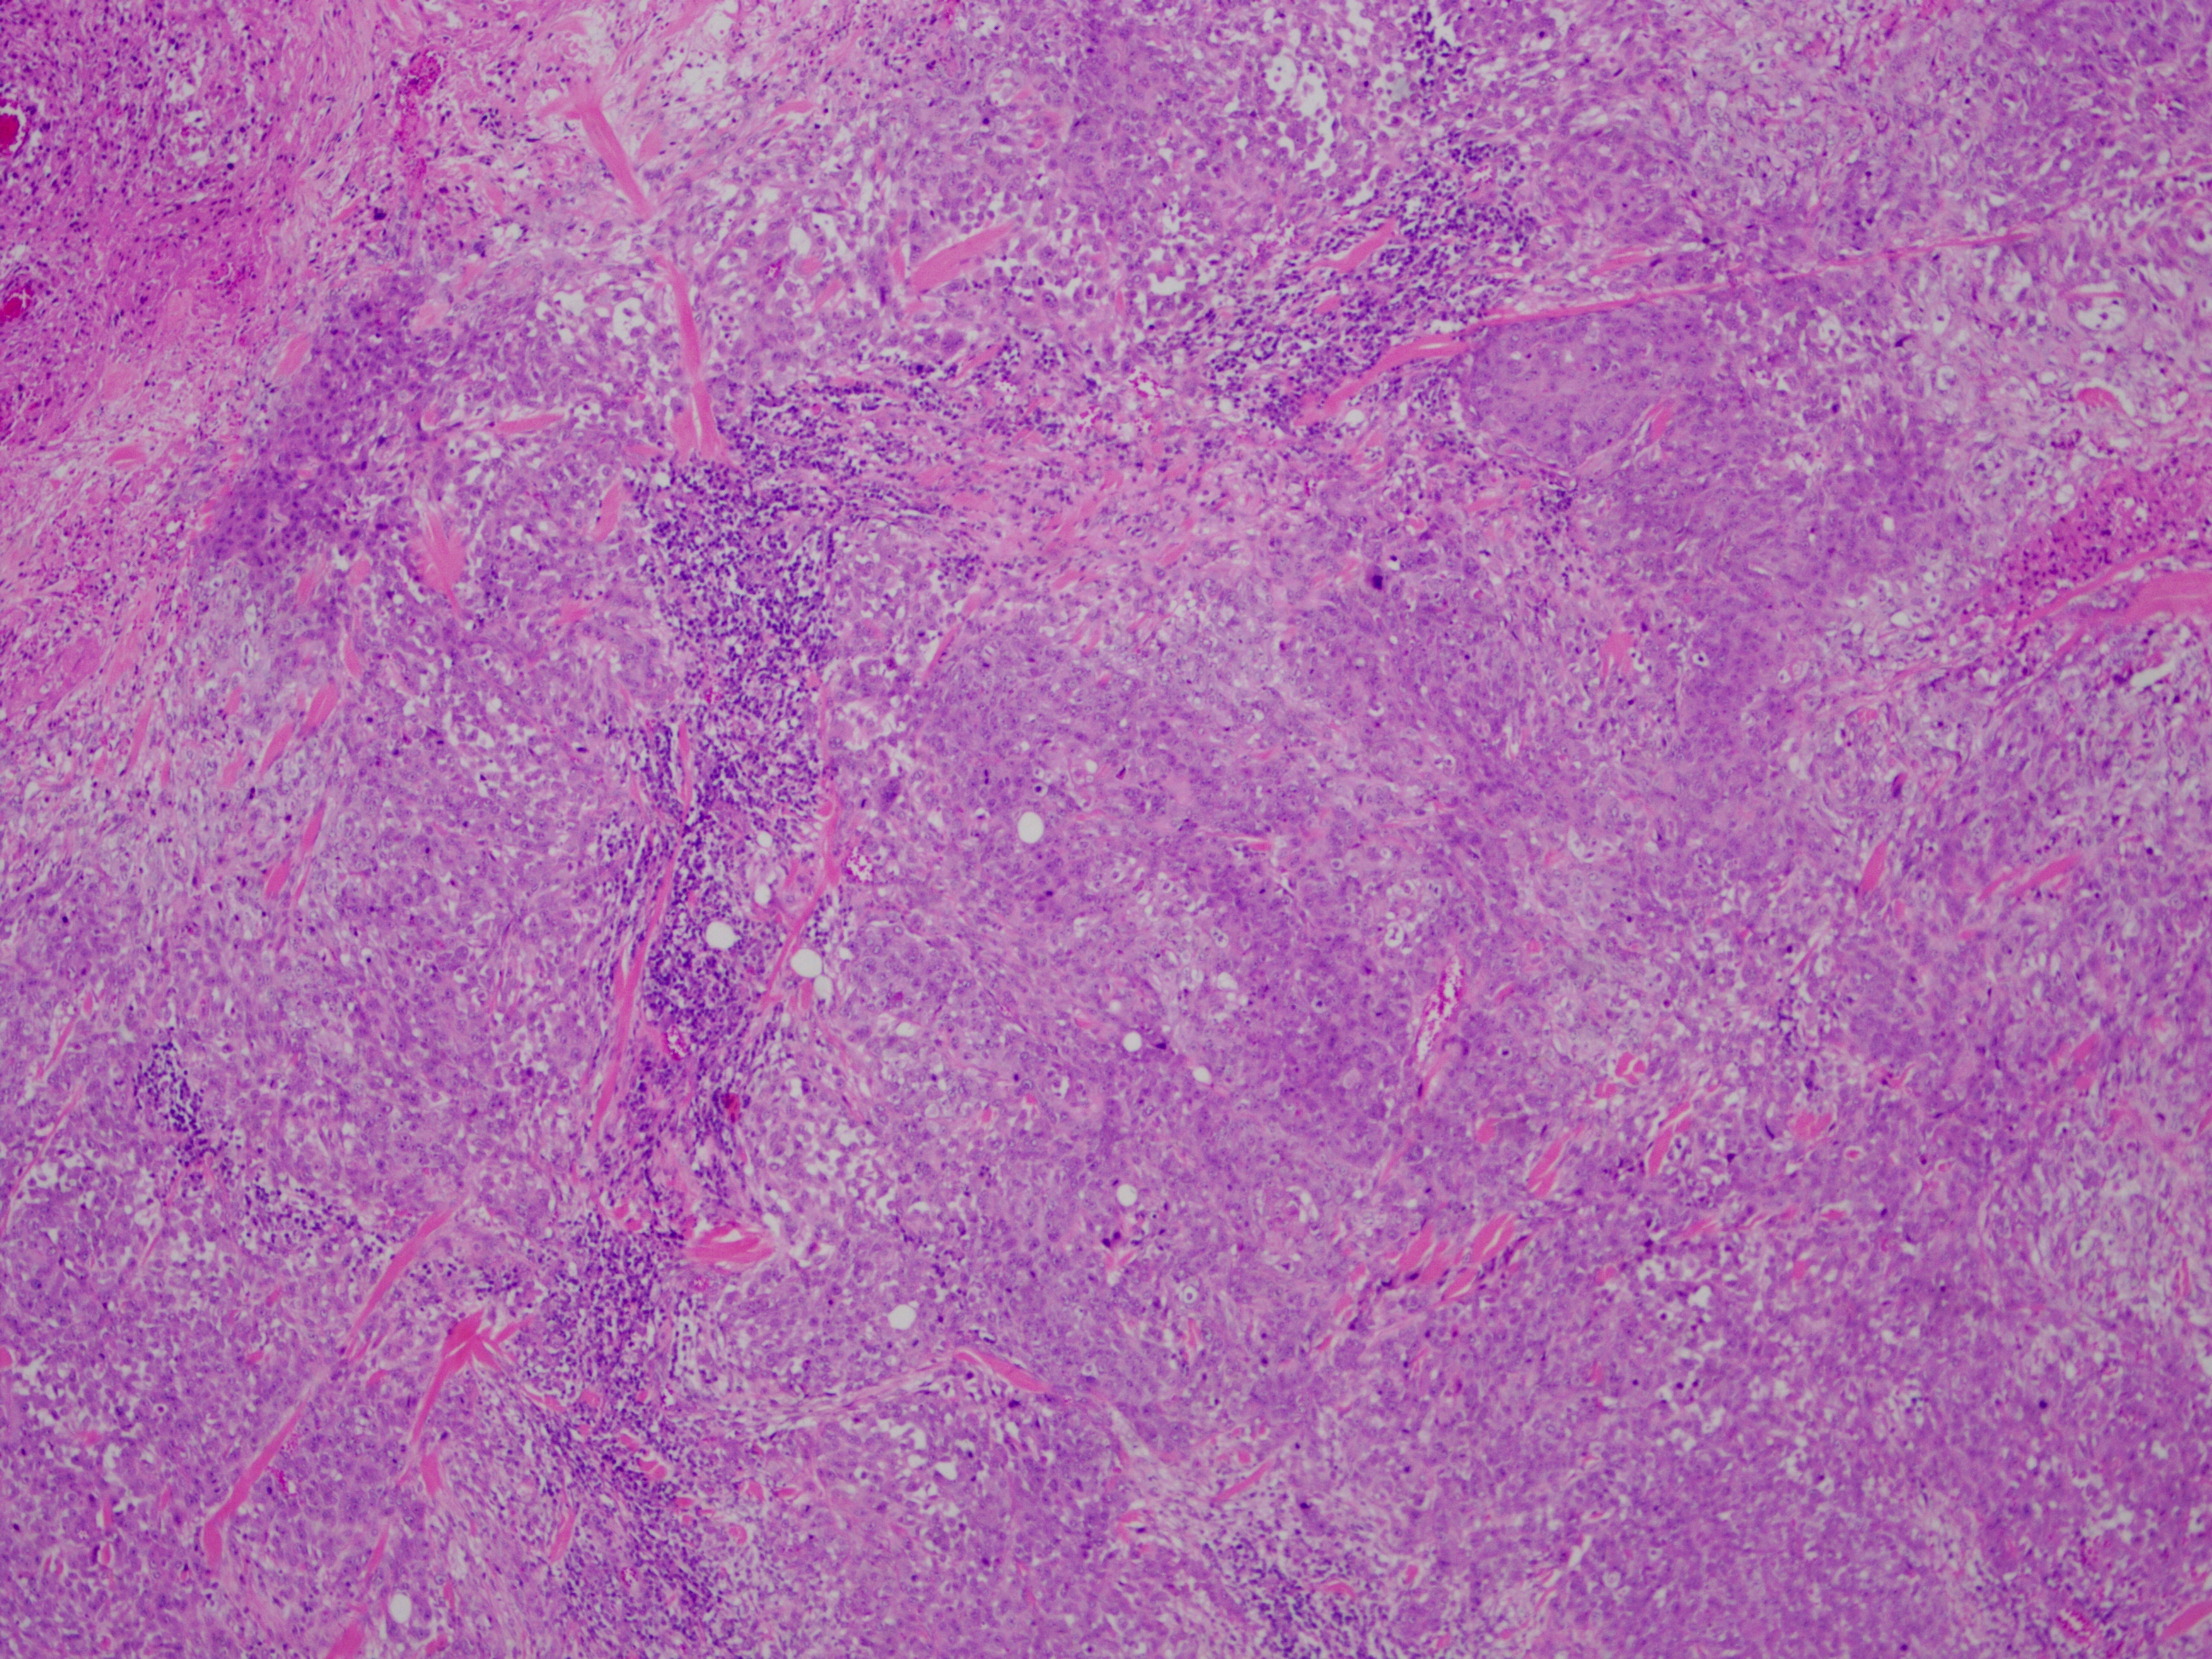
Image 1: H&E stain, total magnification 40×.
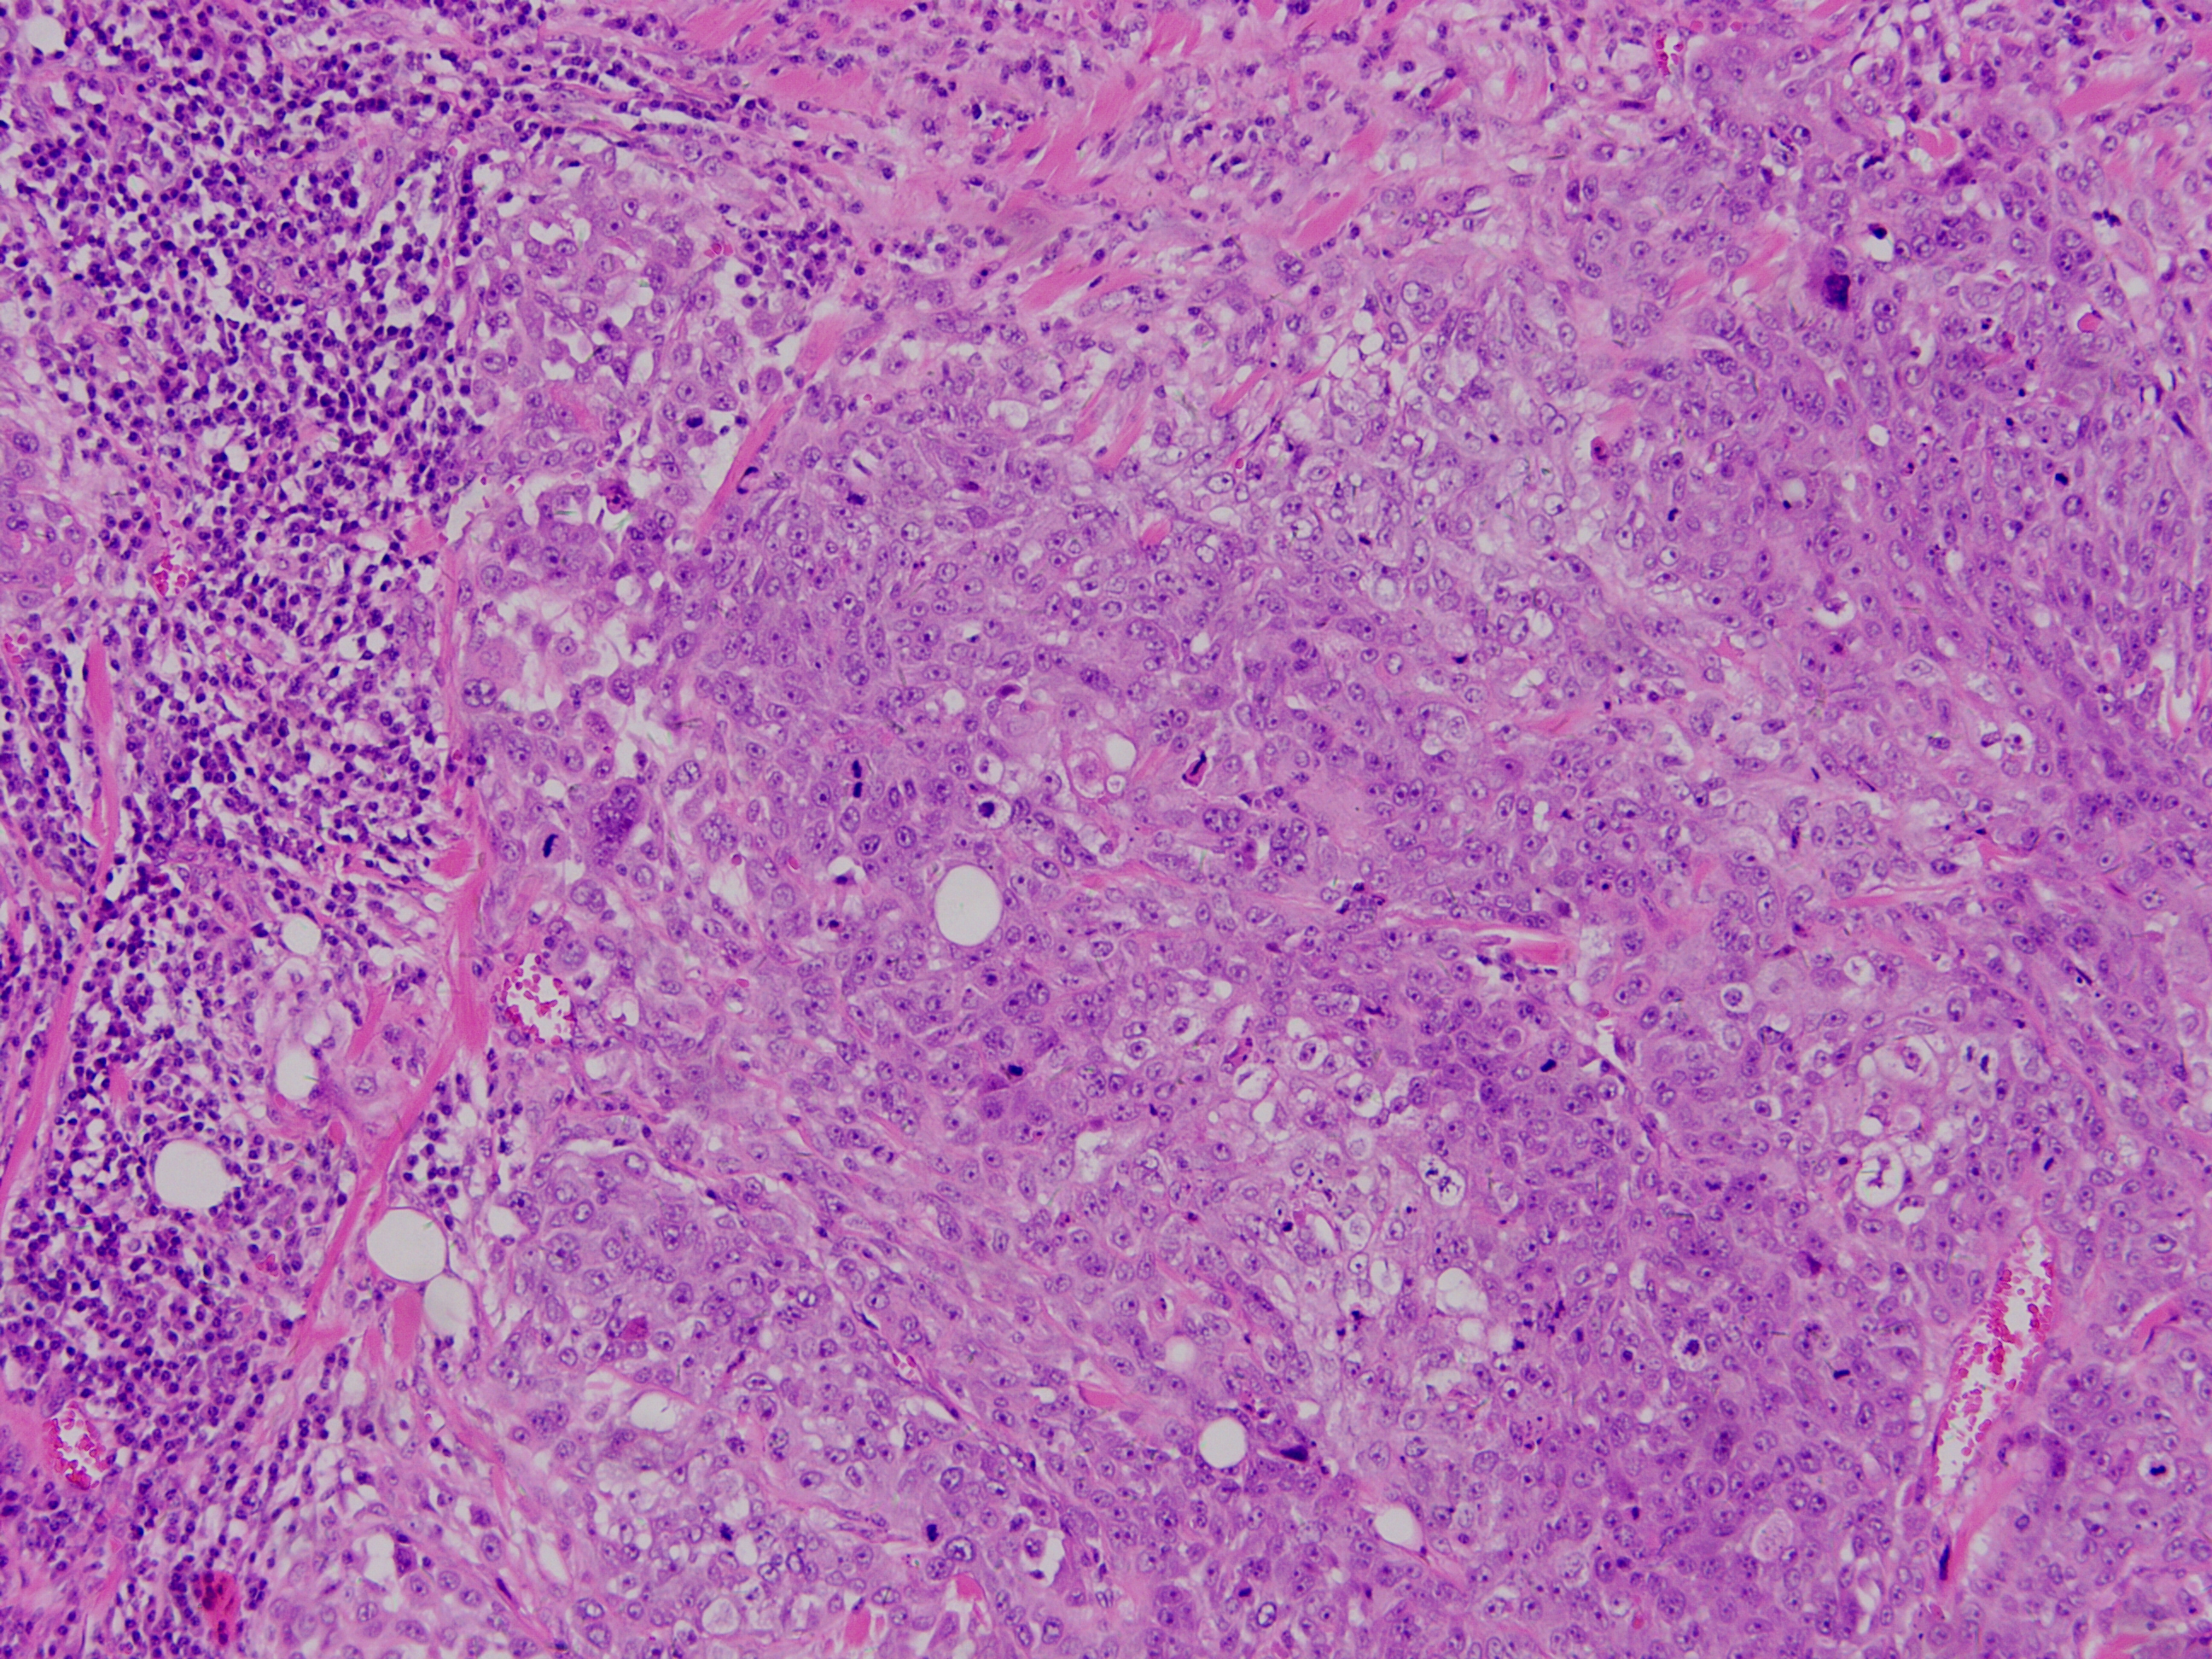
Image 2: H&E stain, total magnification 100×.
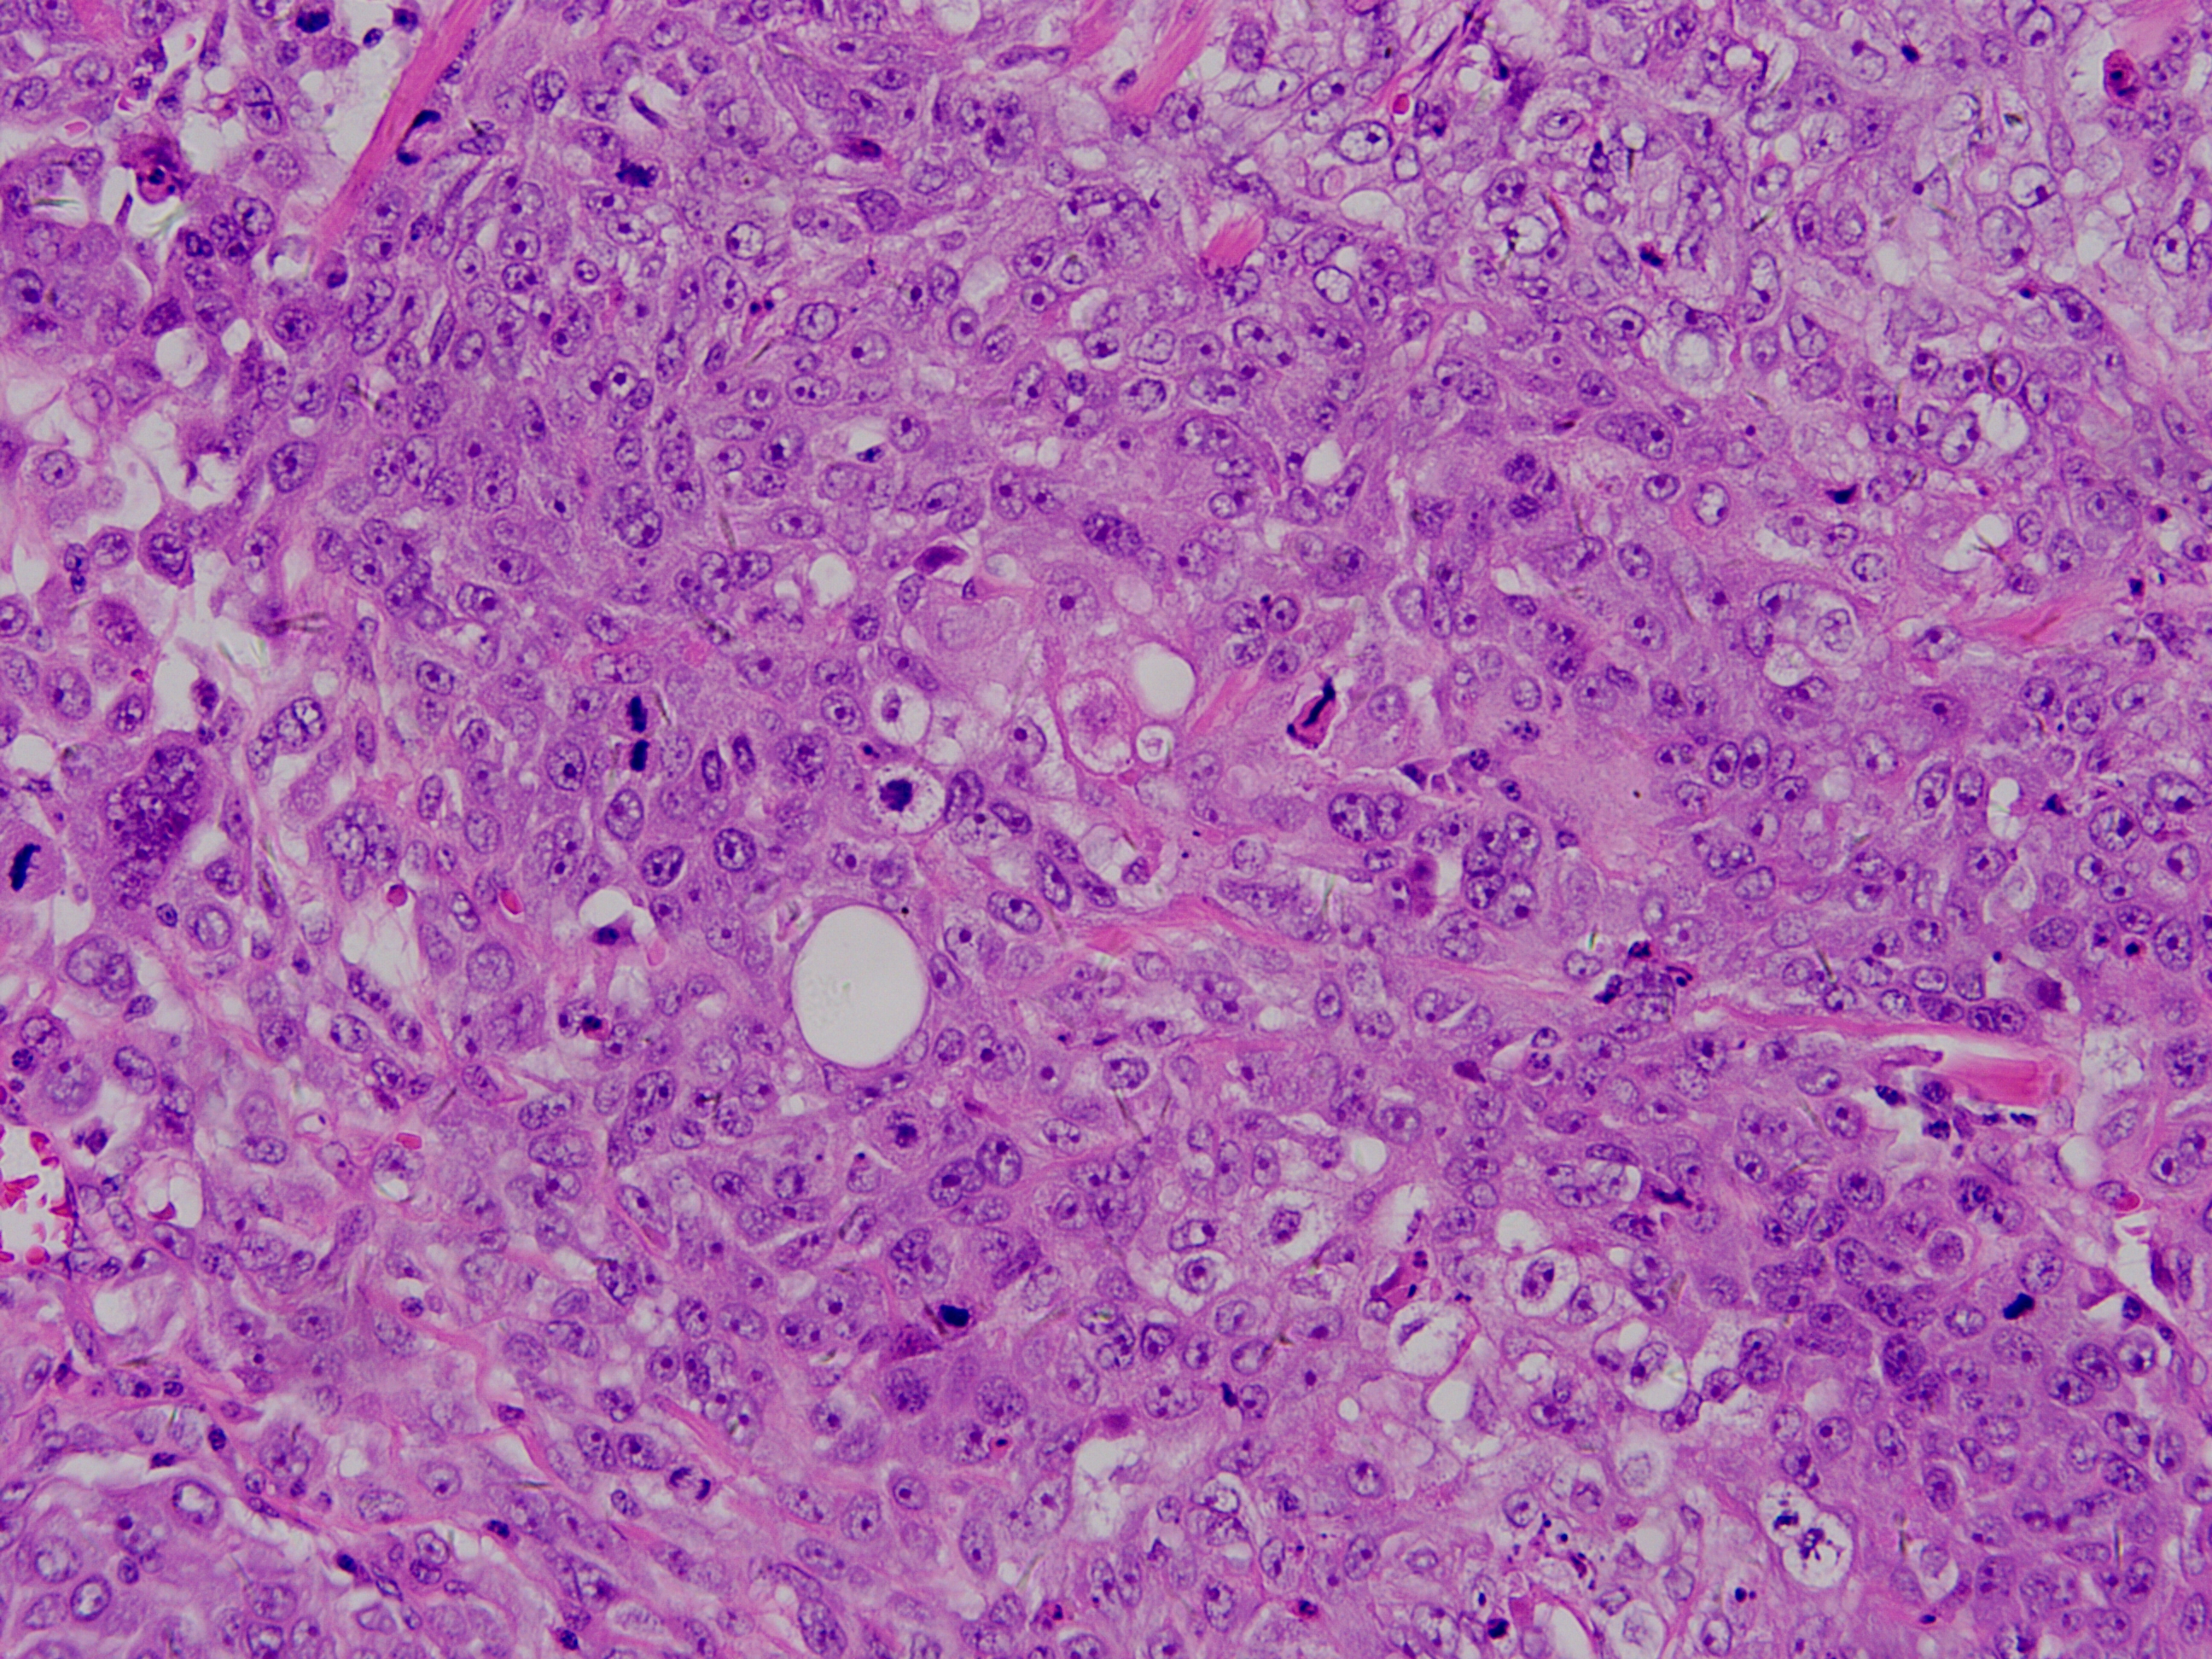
Image 3: H&E stain, total magnification 200×.
Histology of a lesion of the oral cavity or oropharynx (H&E). The pathologist photographed the lesion.
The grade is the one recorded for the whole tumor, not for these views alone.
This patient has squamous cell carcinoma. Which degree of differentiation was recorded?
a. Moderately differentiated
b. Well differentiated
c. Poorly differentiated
Answer: c. Poorly differentiated.